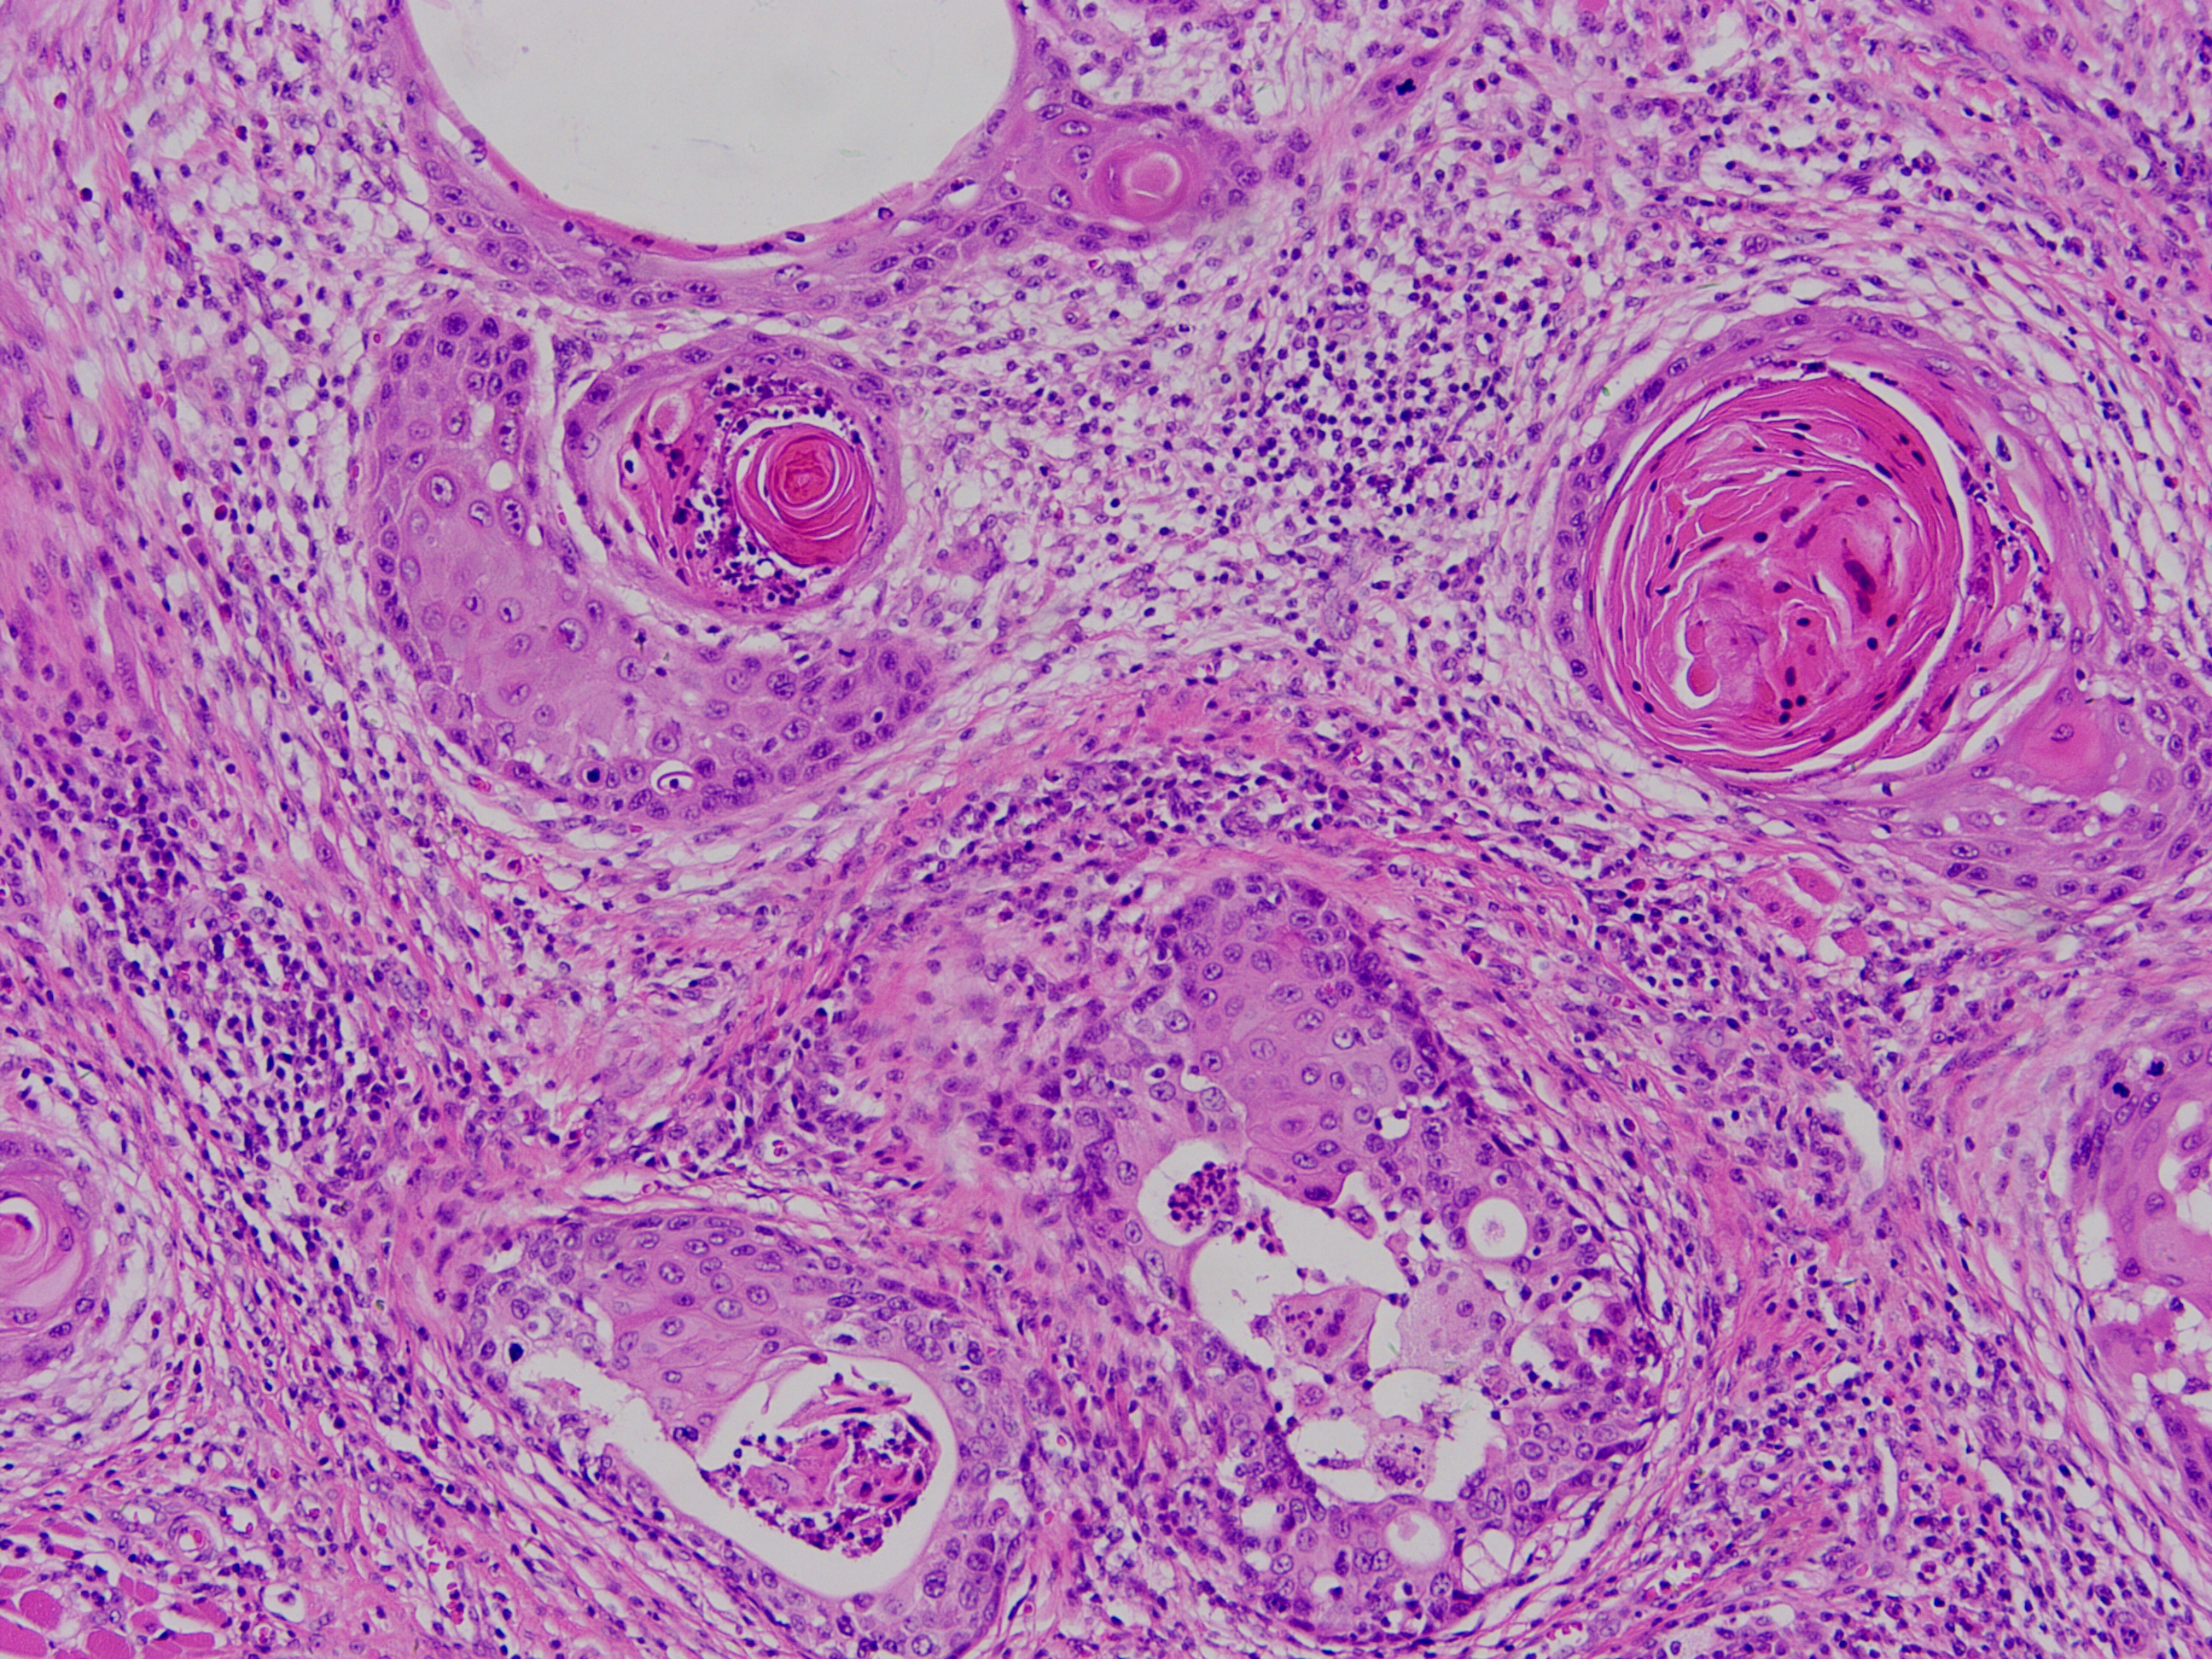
(H&E, ×100)
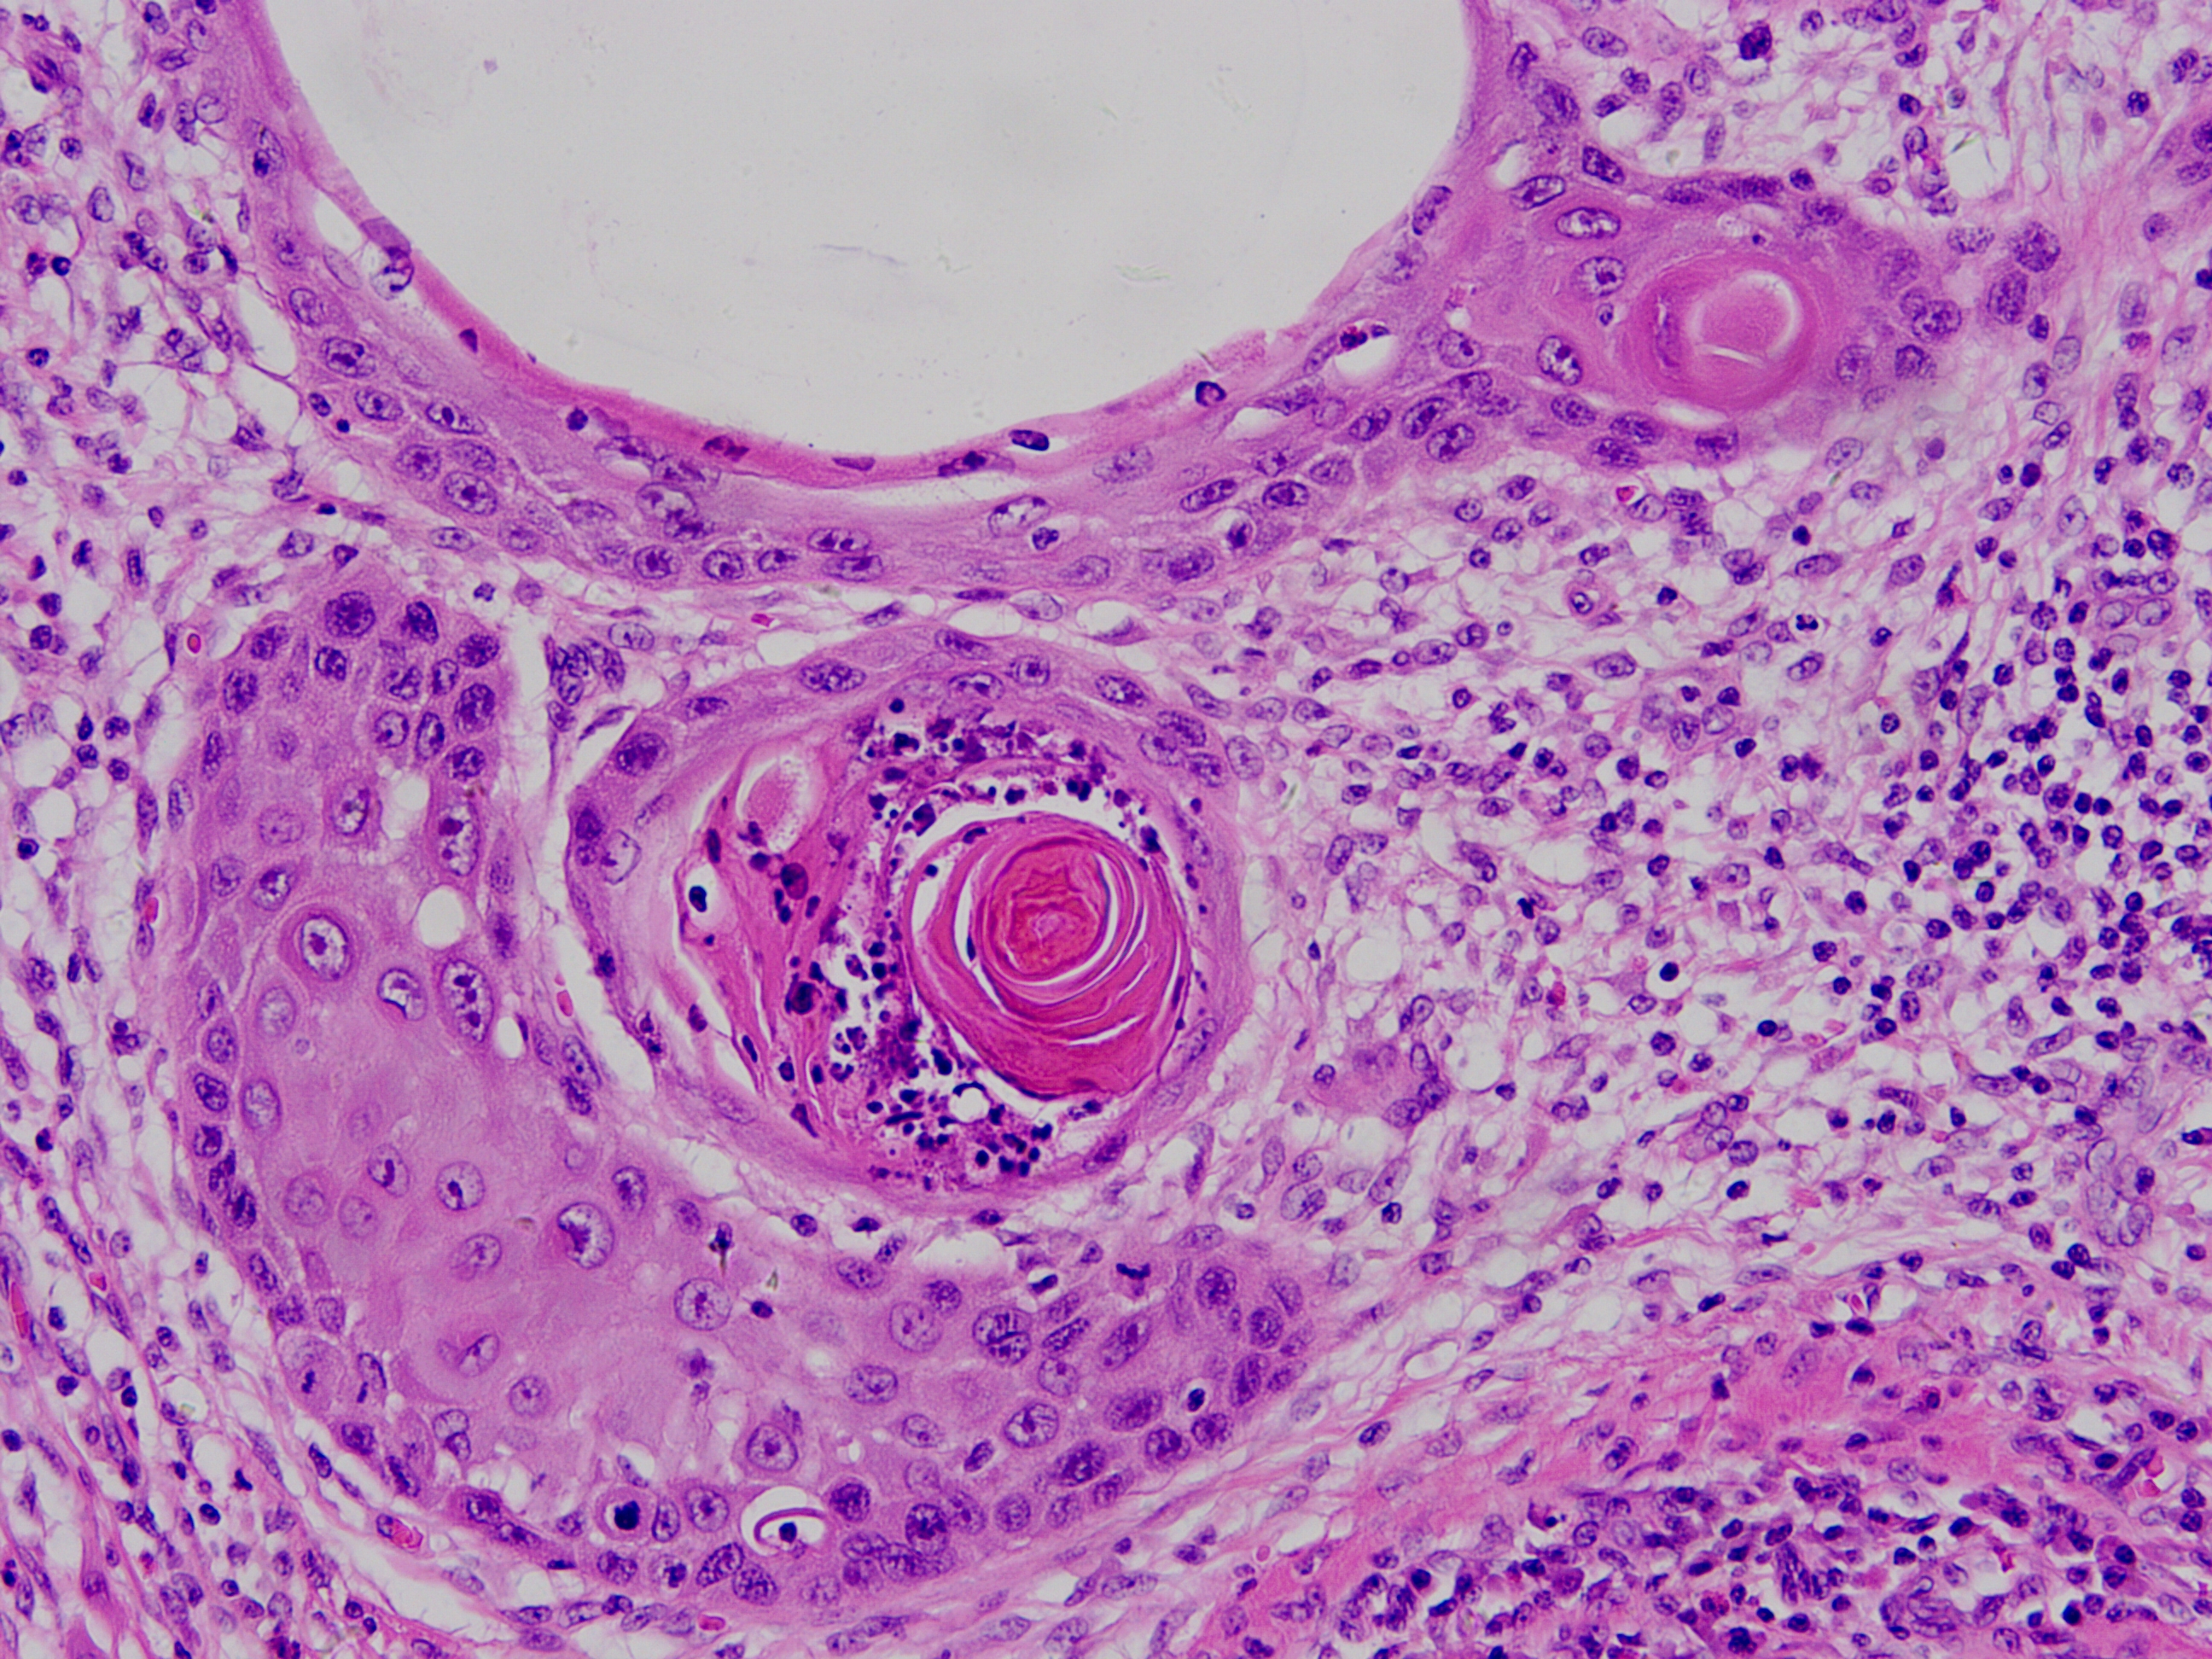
(H&E, ×200)
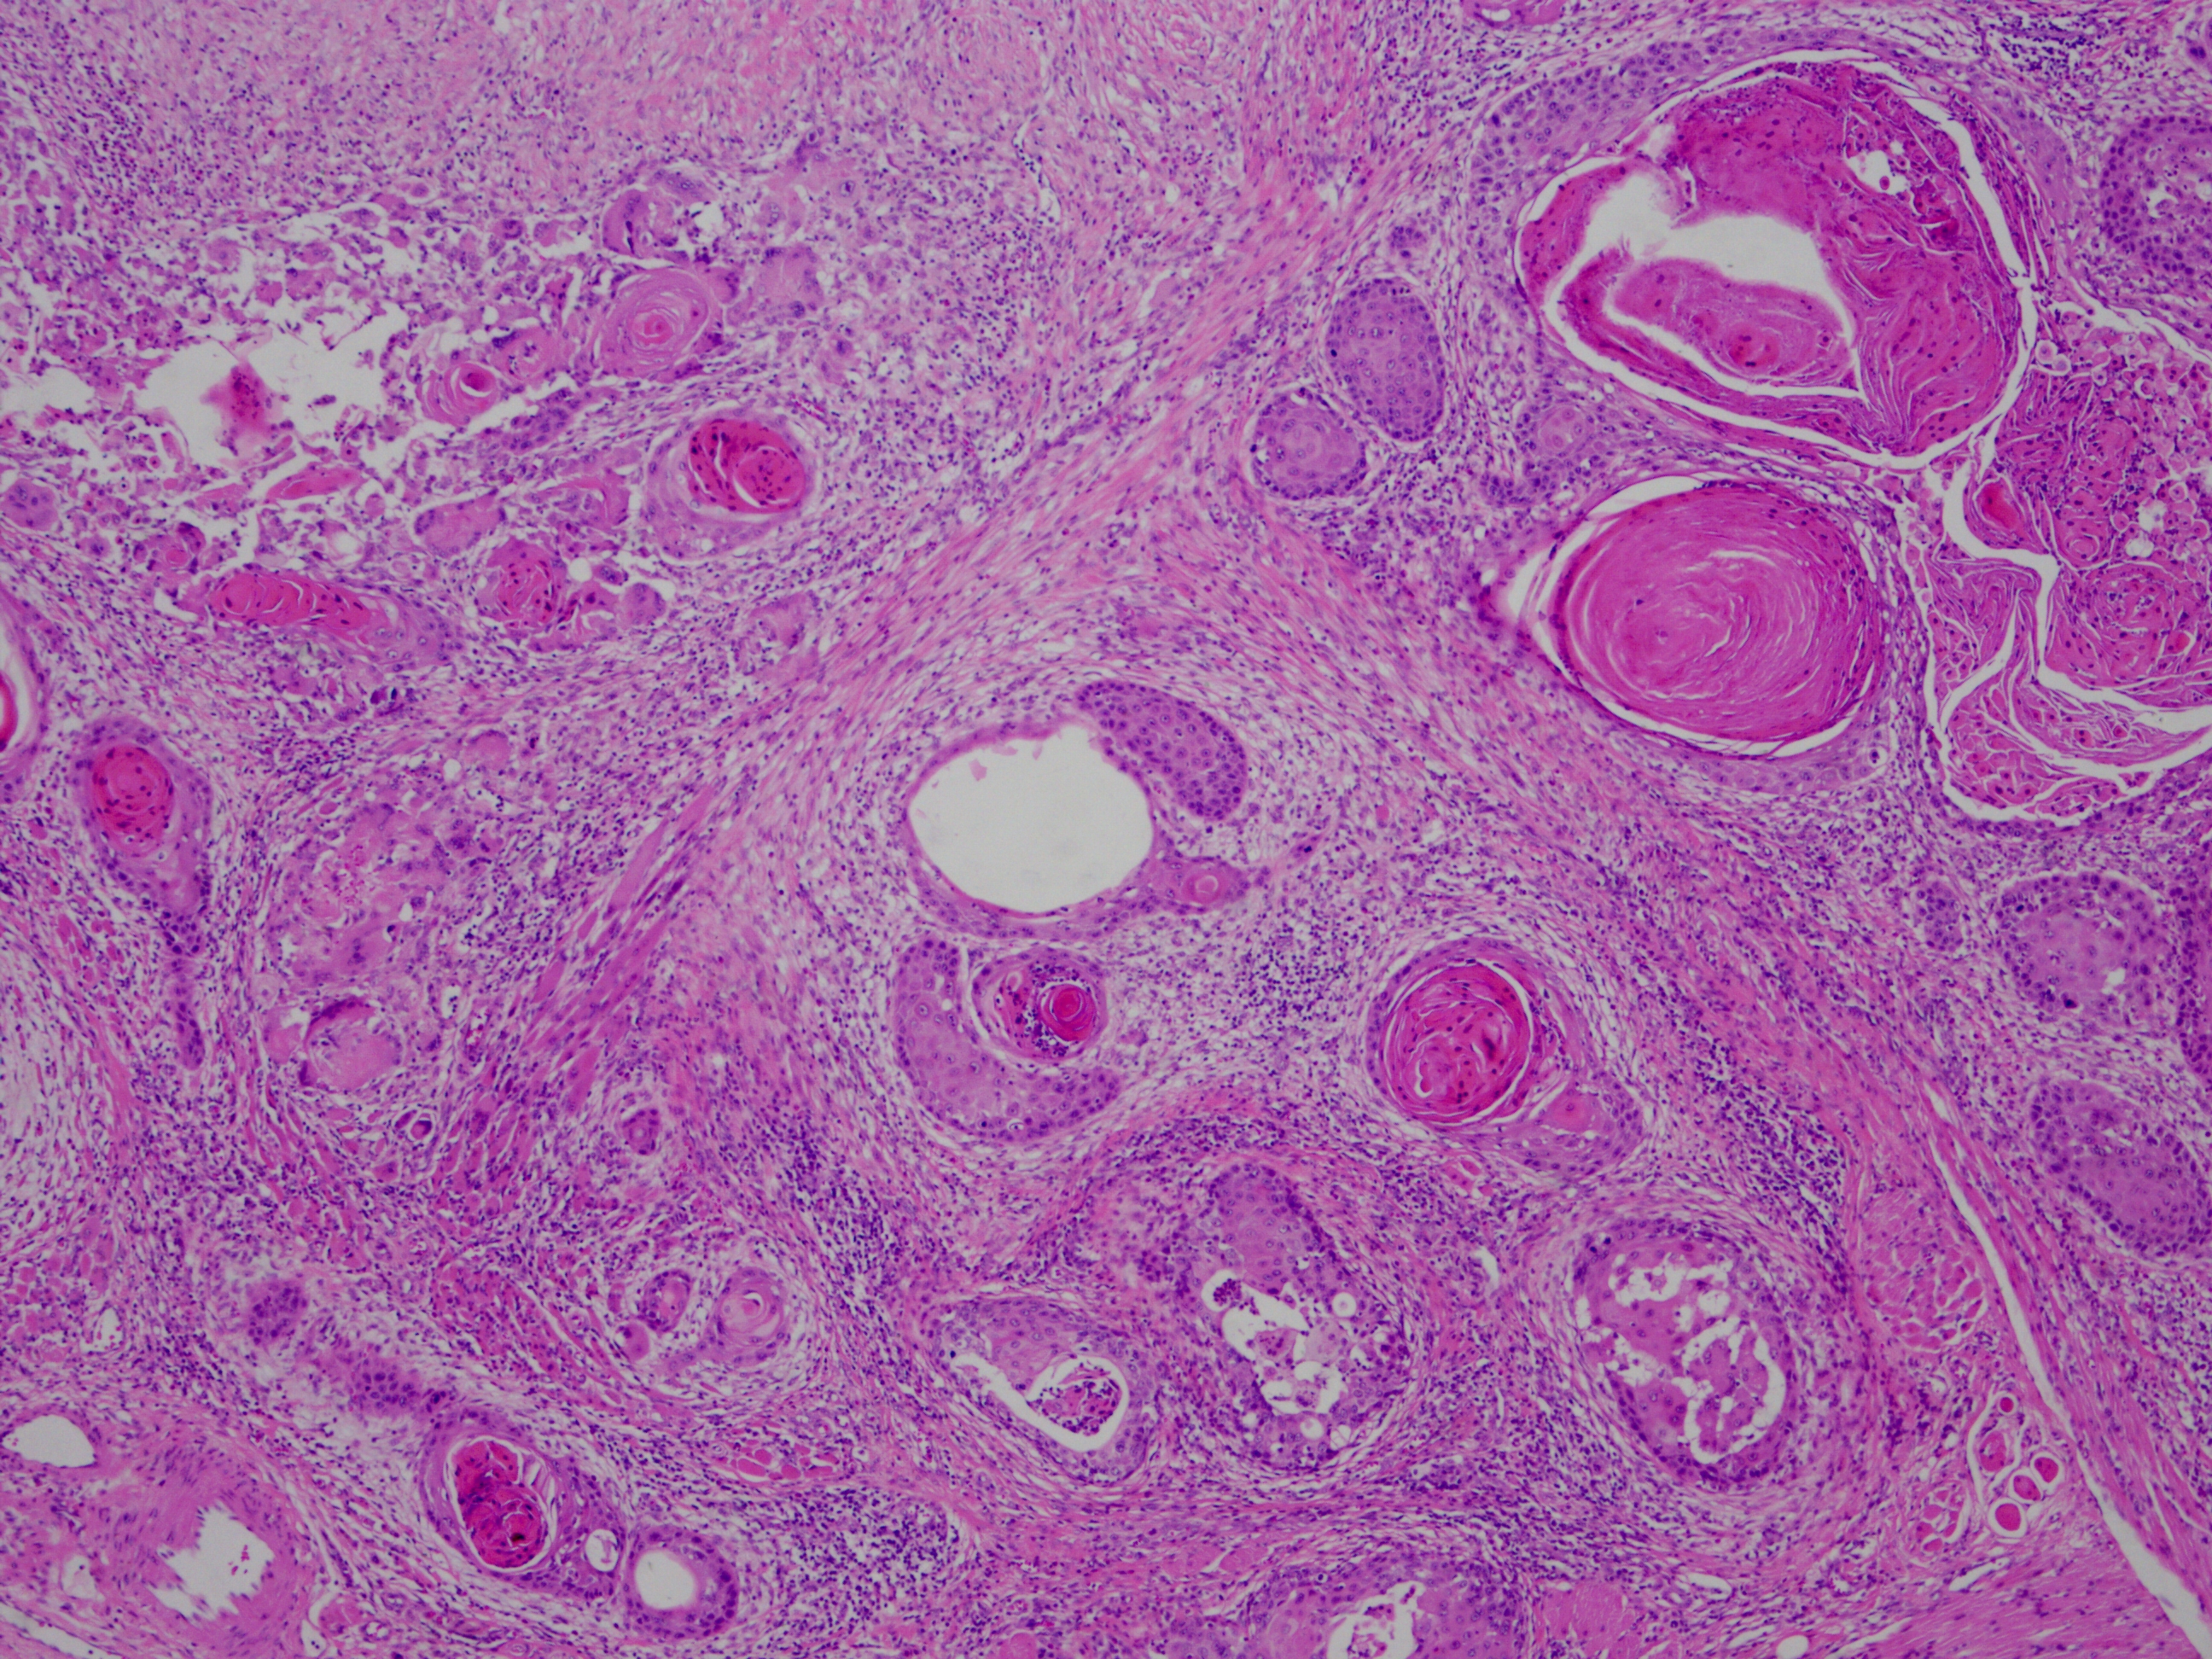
(H&E, ×40)
H&E section from the tongue showing the core of the tumor.
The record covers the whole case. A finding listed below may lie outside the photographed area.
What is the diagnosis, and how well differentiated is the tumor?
Moderately differentiated squamous cell carcinoma (G2).
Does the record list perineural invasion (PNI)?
No.
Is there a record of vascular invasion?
No, none was recorded.
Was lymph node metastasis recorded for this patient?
Yes, this was recorded.
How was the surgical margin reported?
Clear of tumor.